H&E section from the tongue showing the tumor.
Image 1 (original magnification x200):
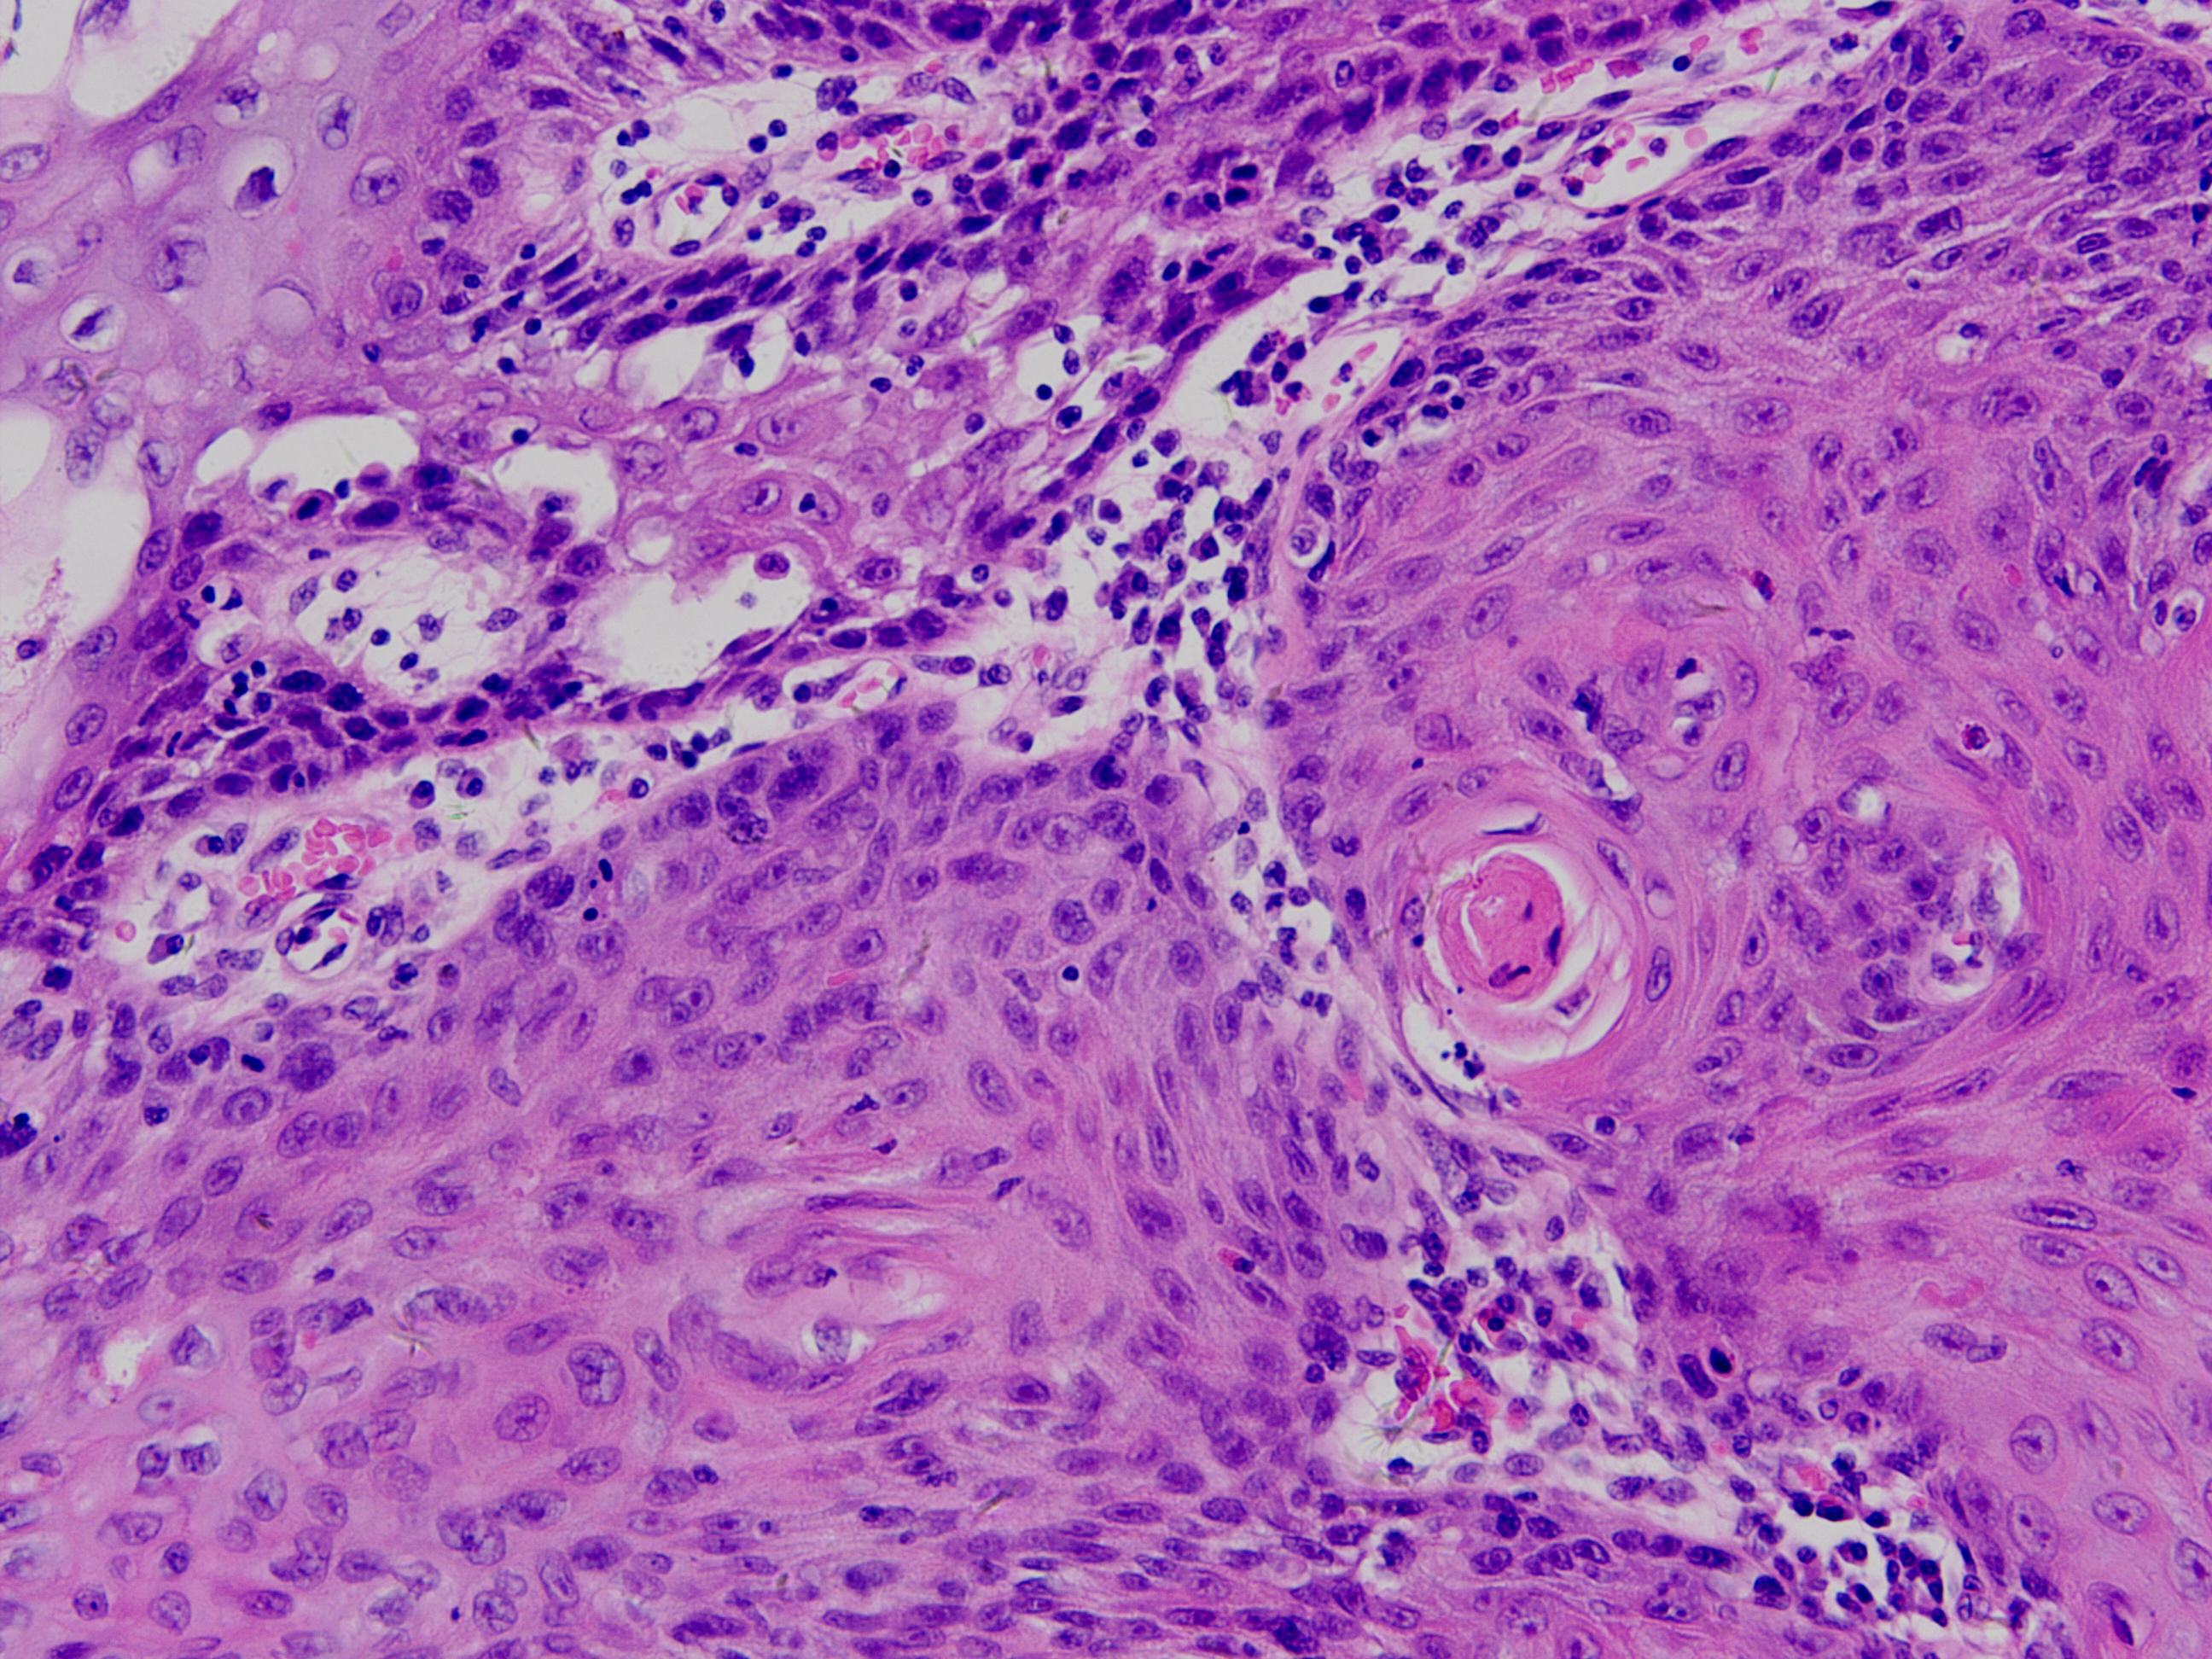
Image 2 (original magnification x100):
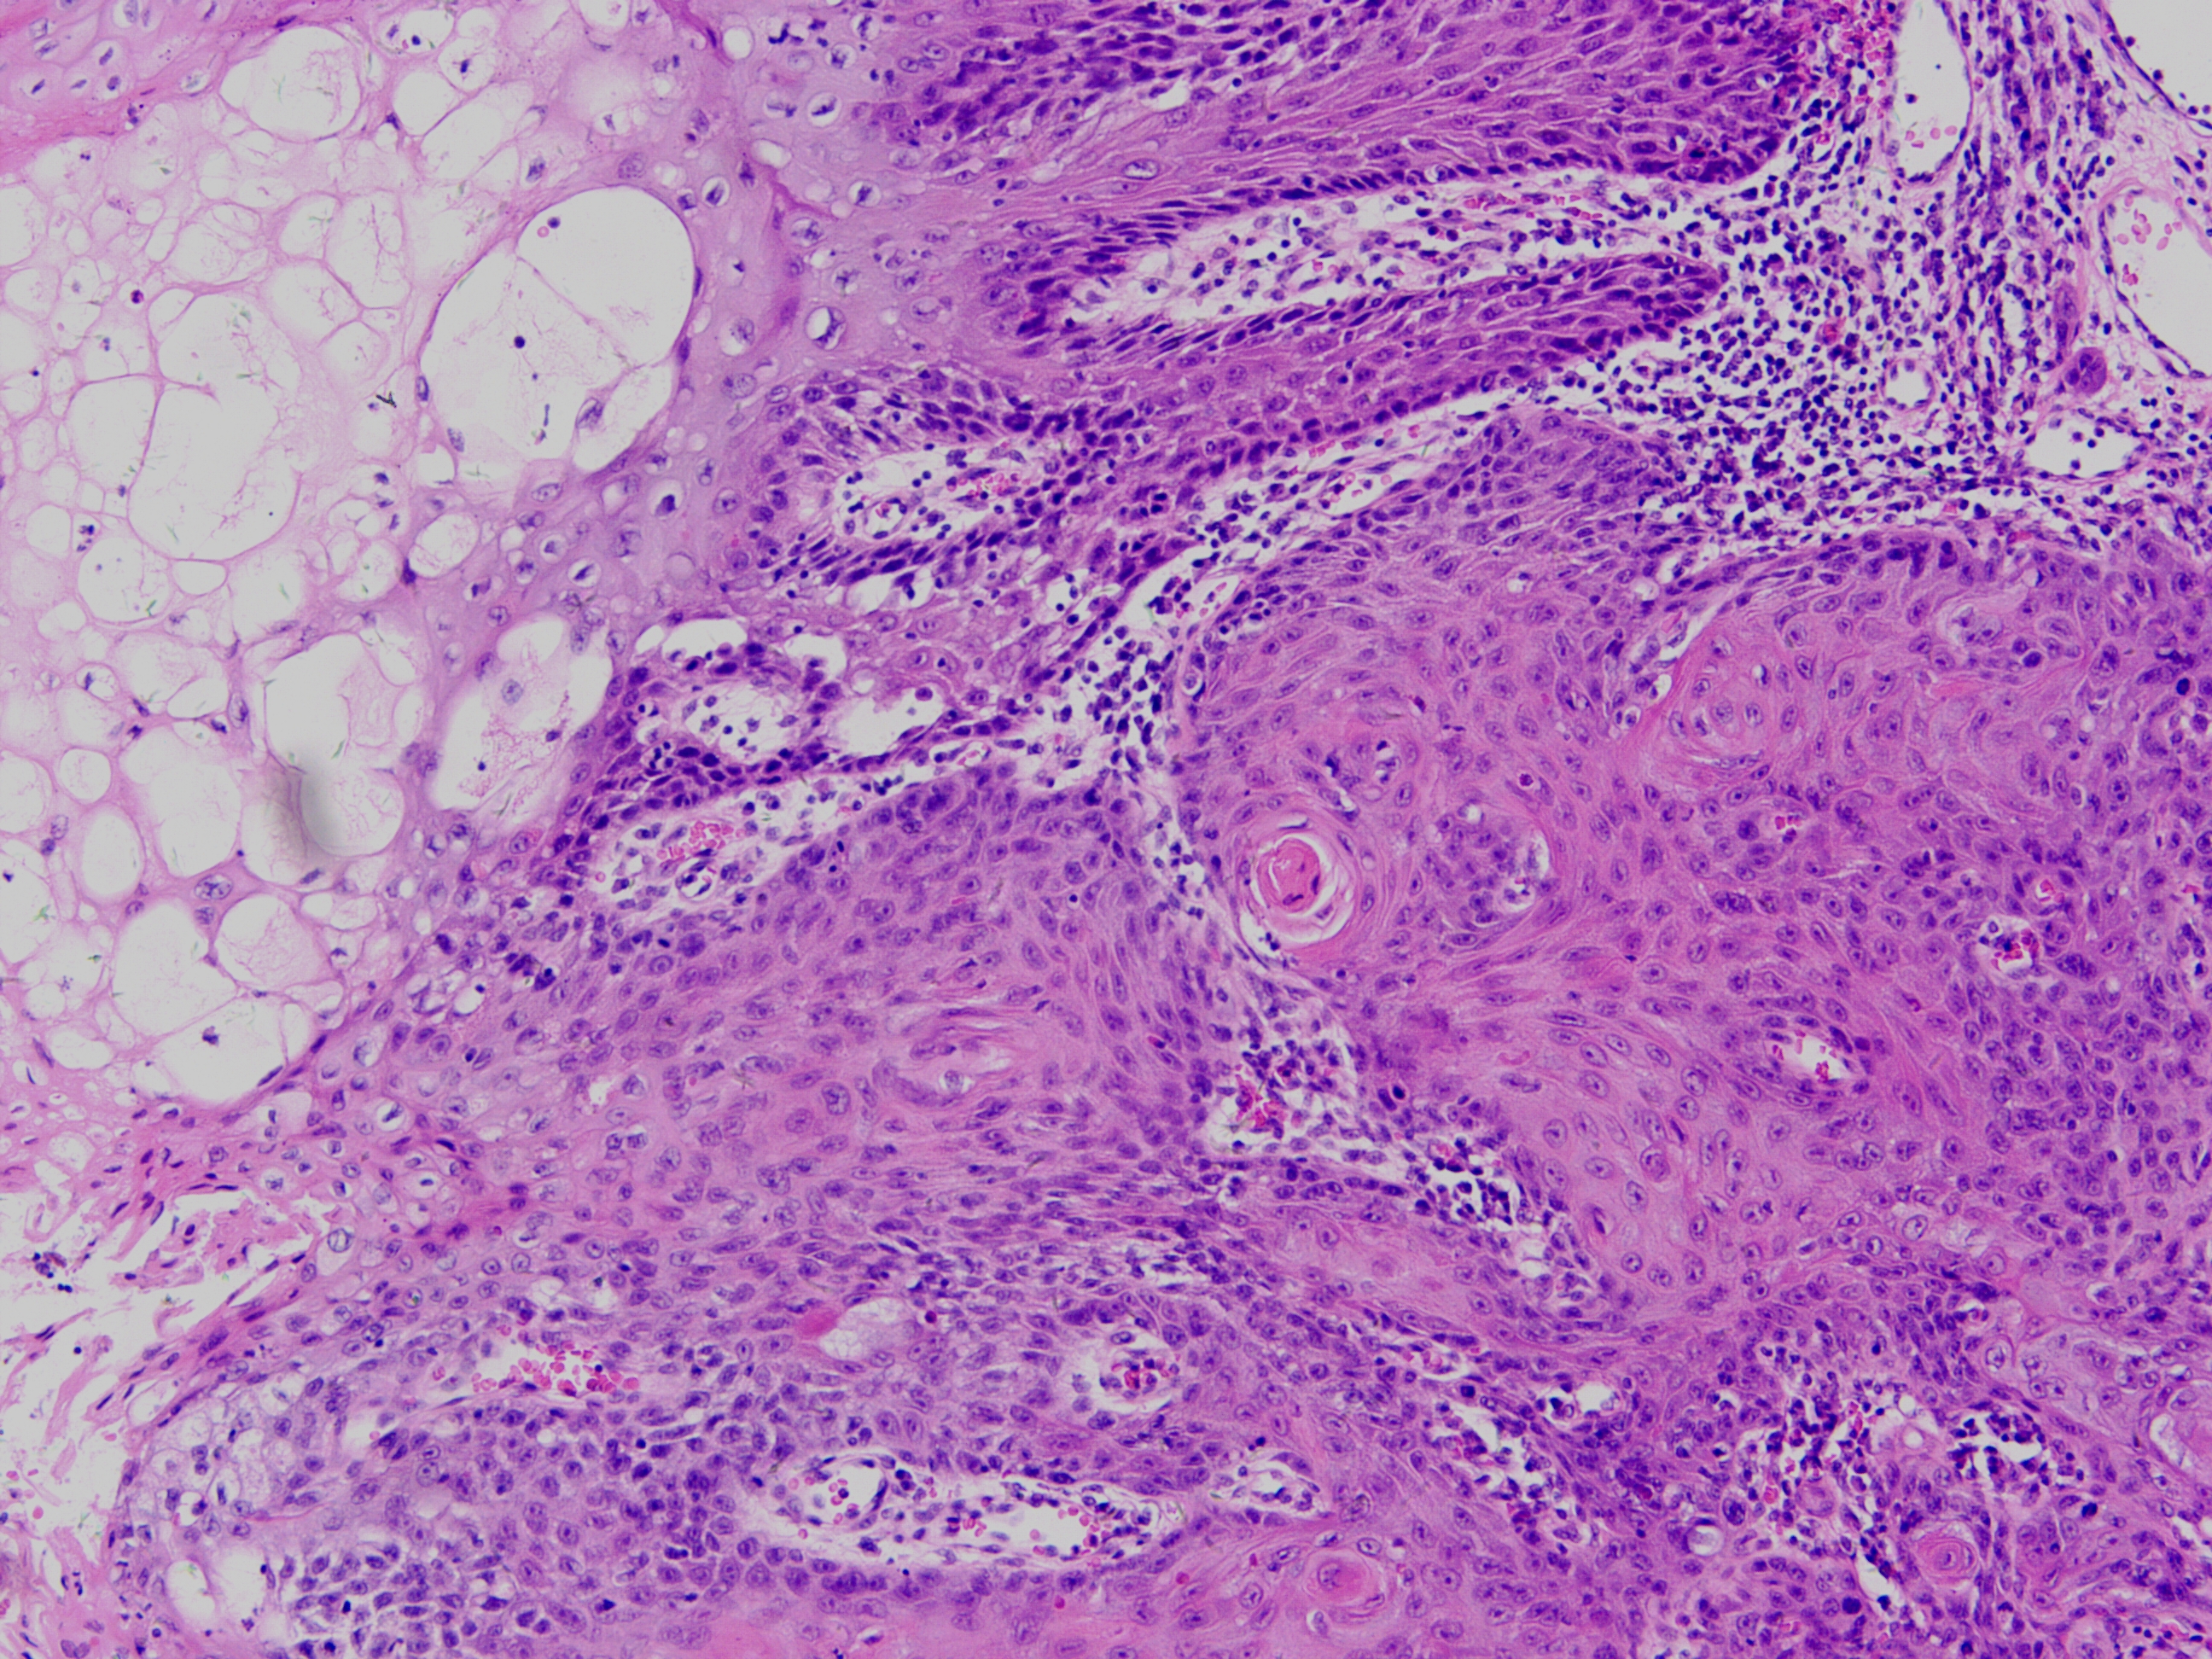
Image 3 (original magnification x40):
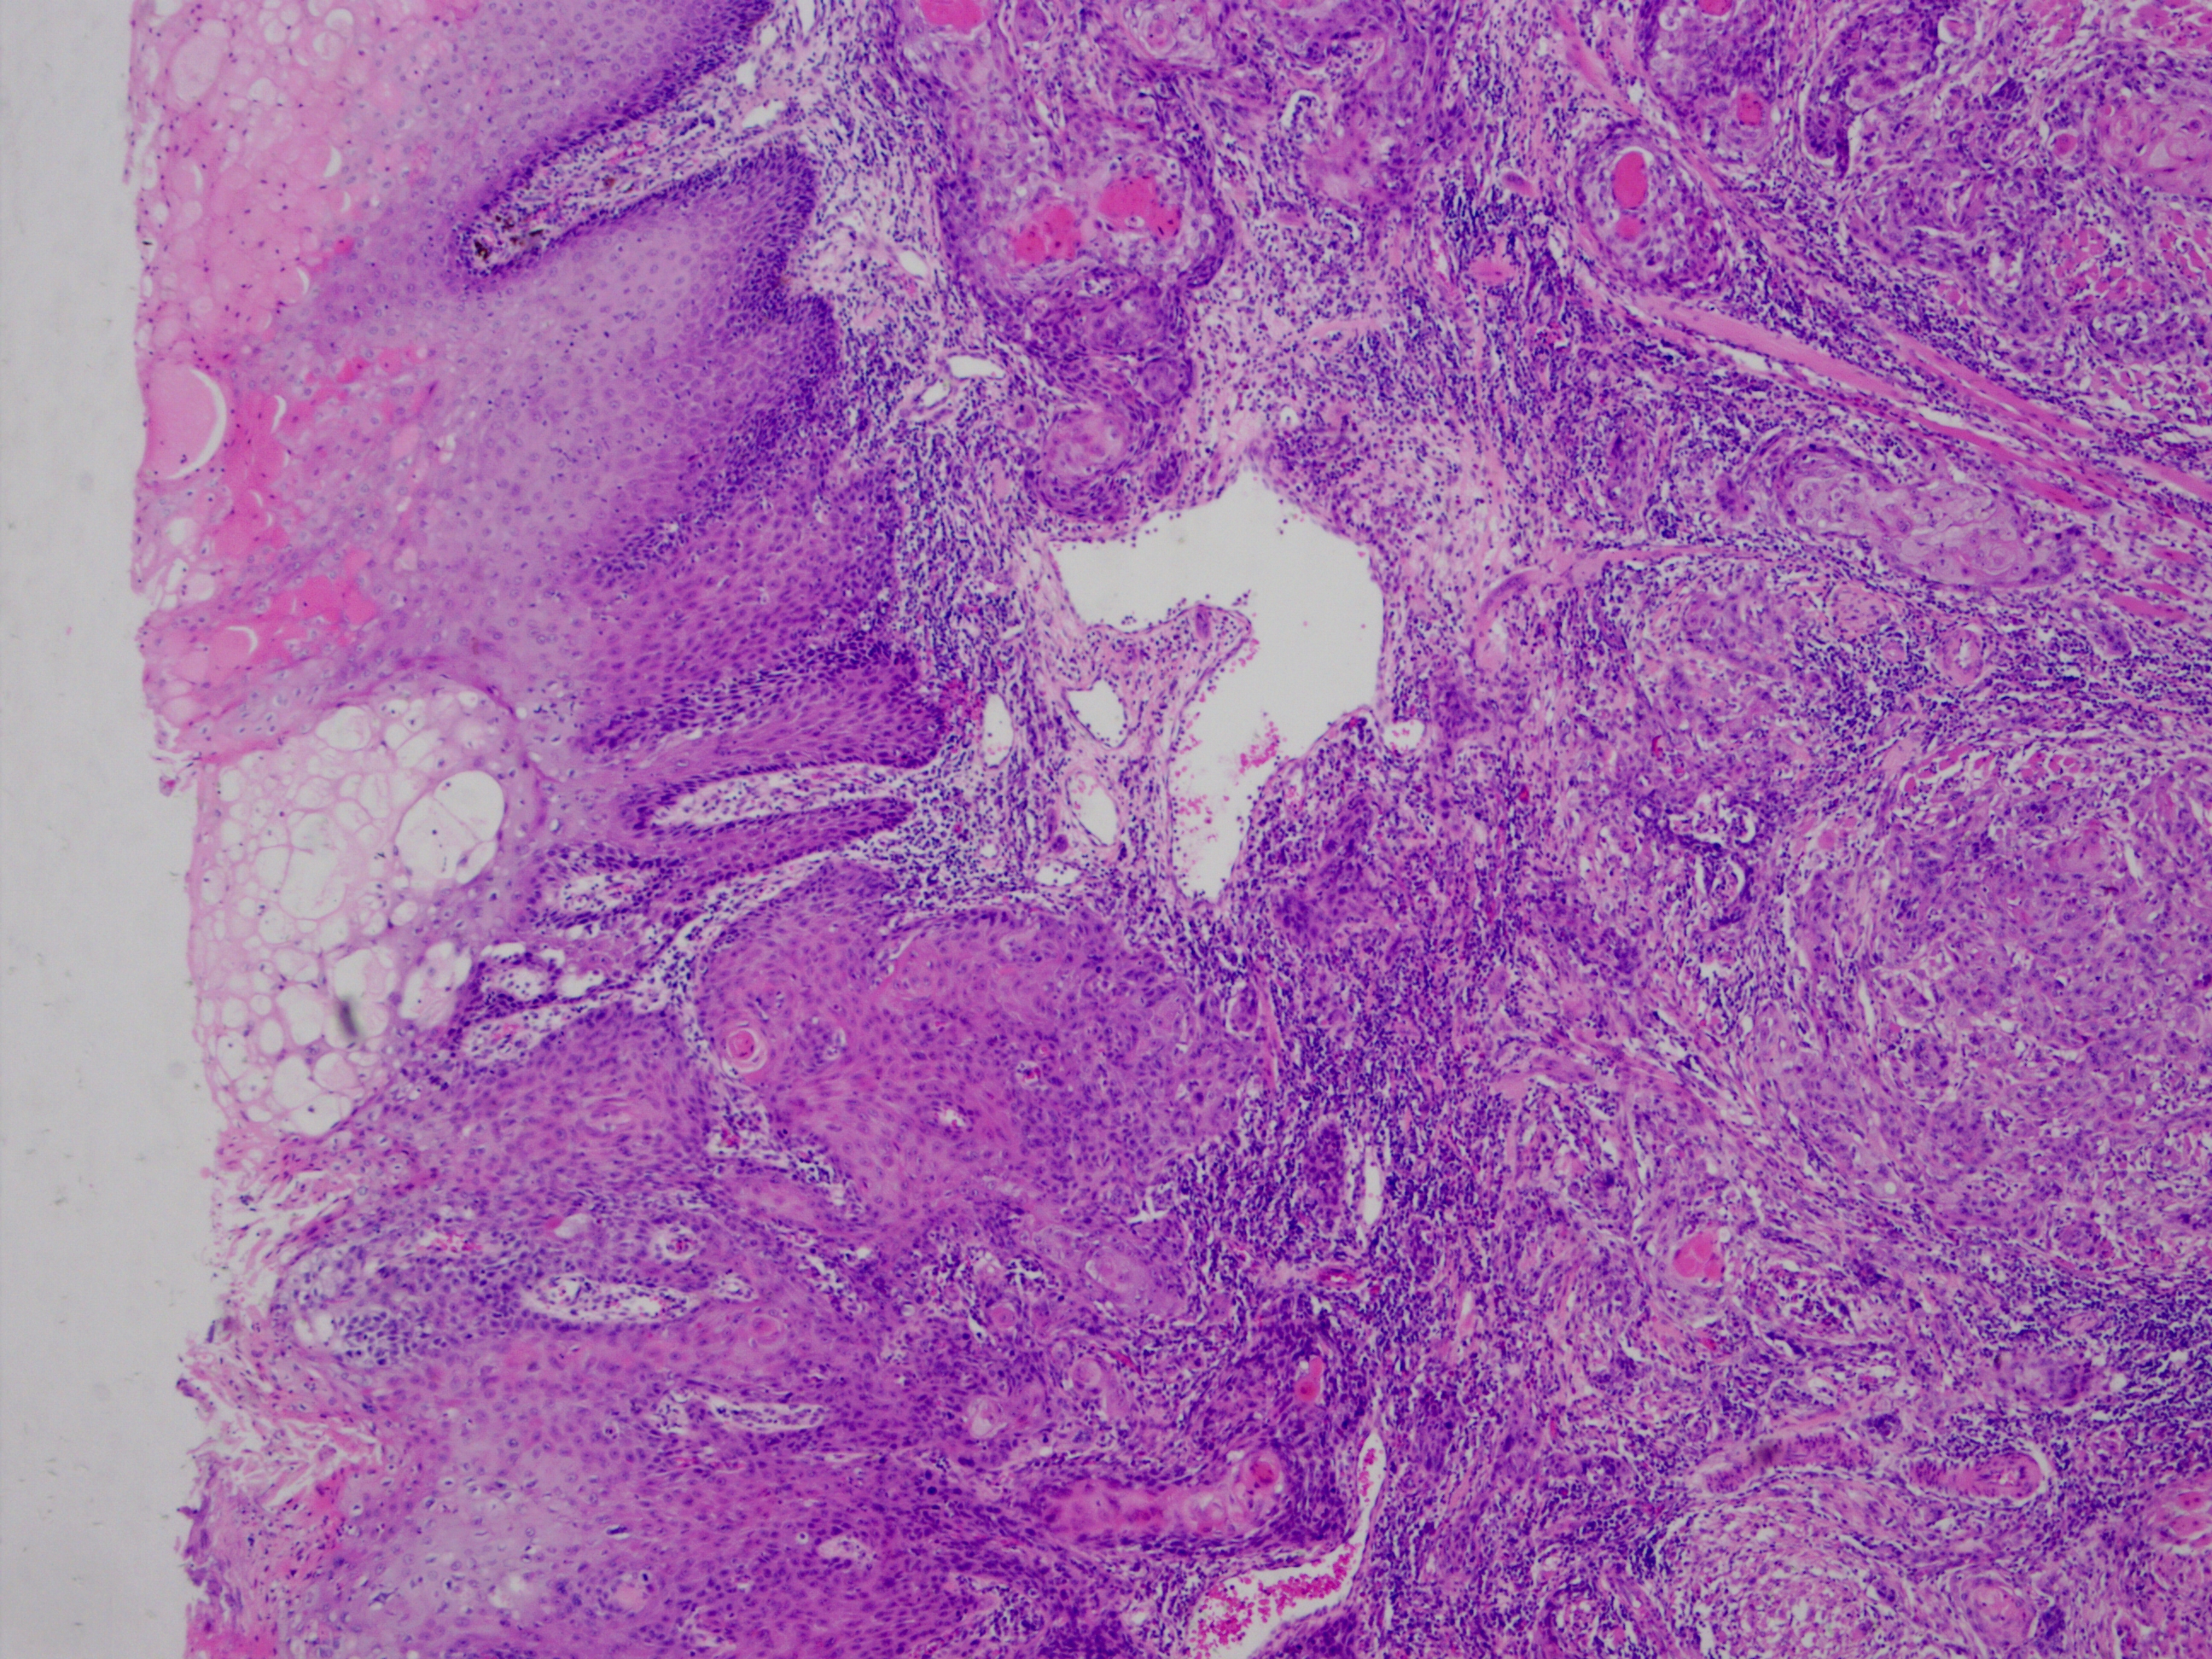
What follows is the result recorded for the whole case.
Diagnosis: oral squamous cell carcinoma
Differentiation: moderately differentiated